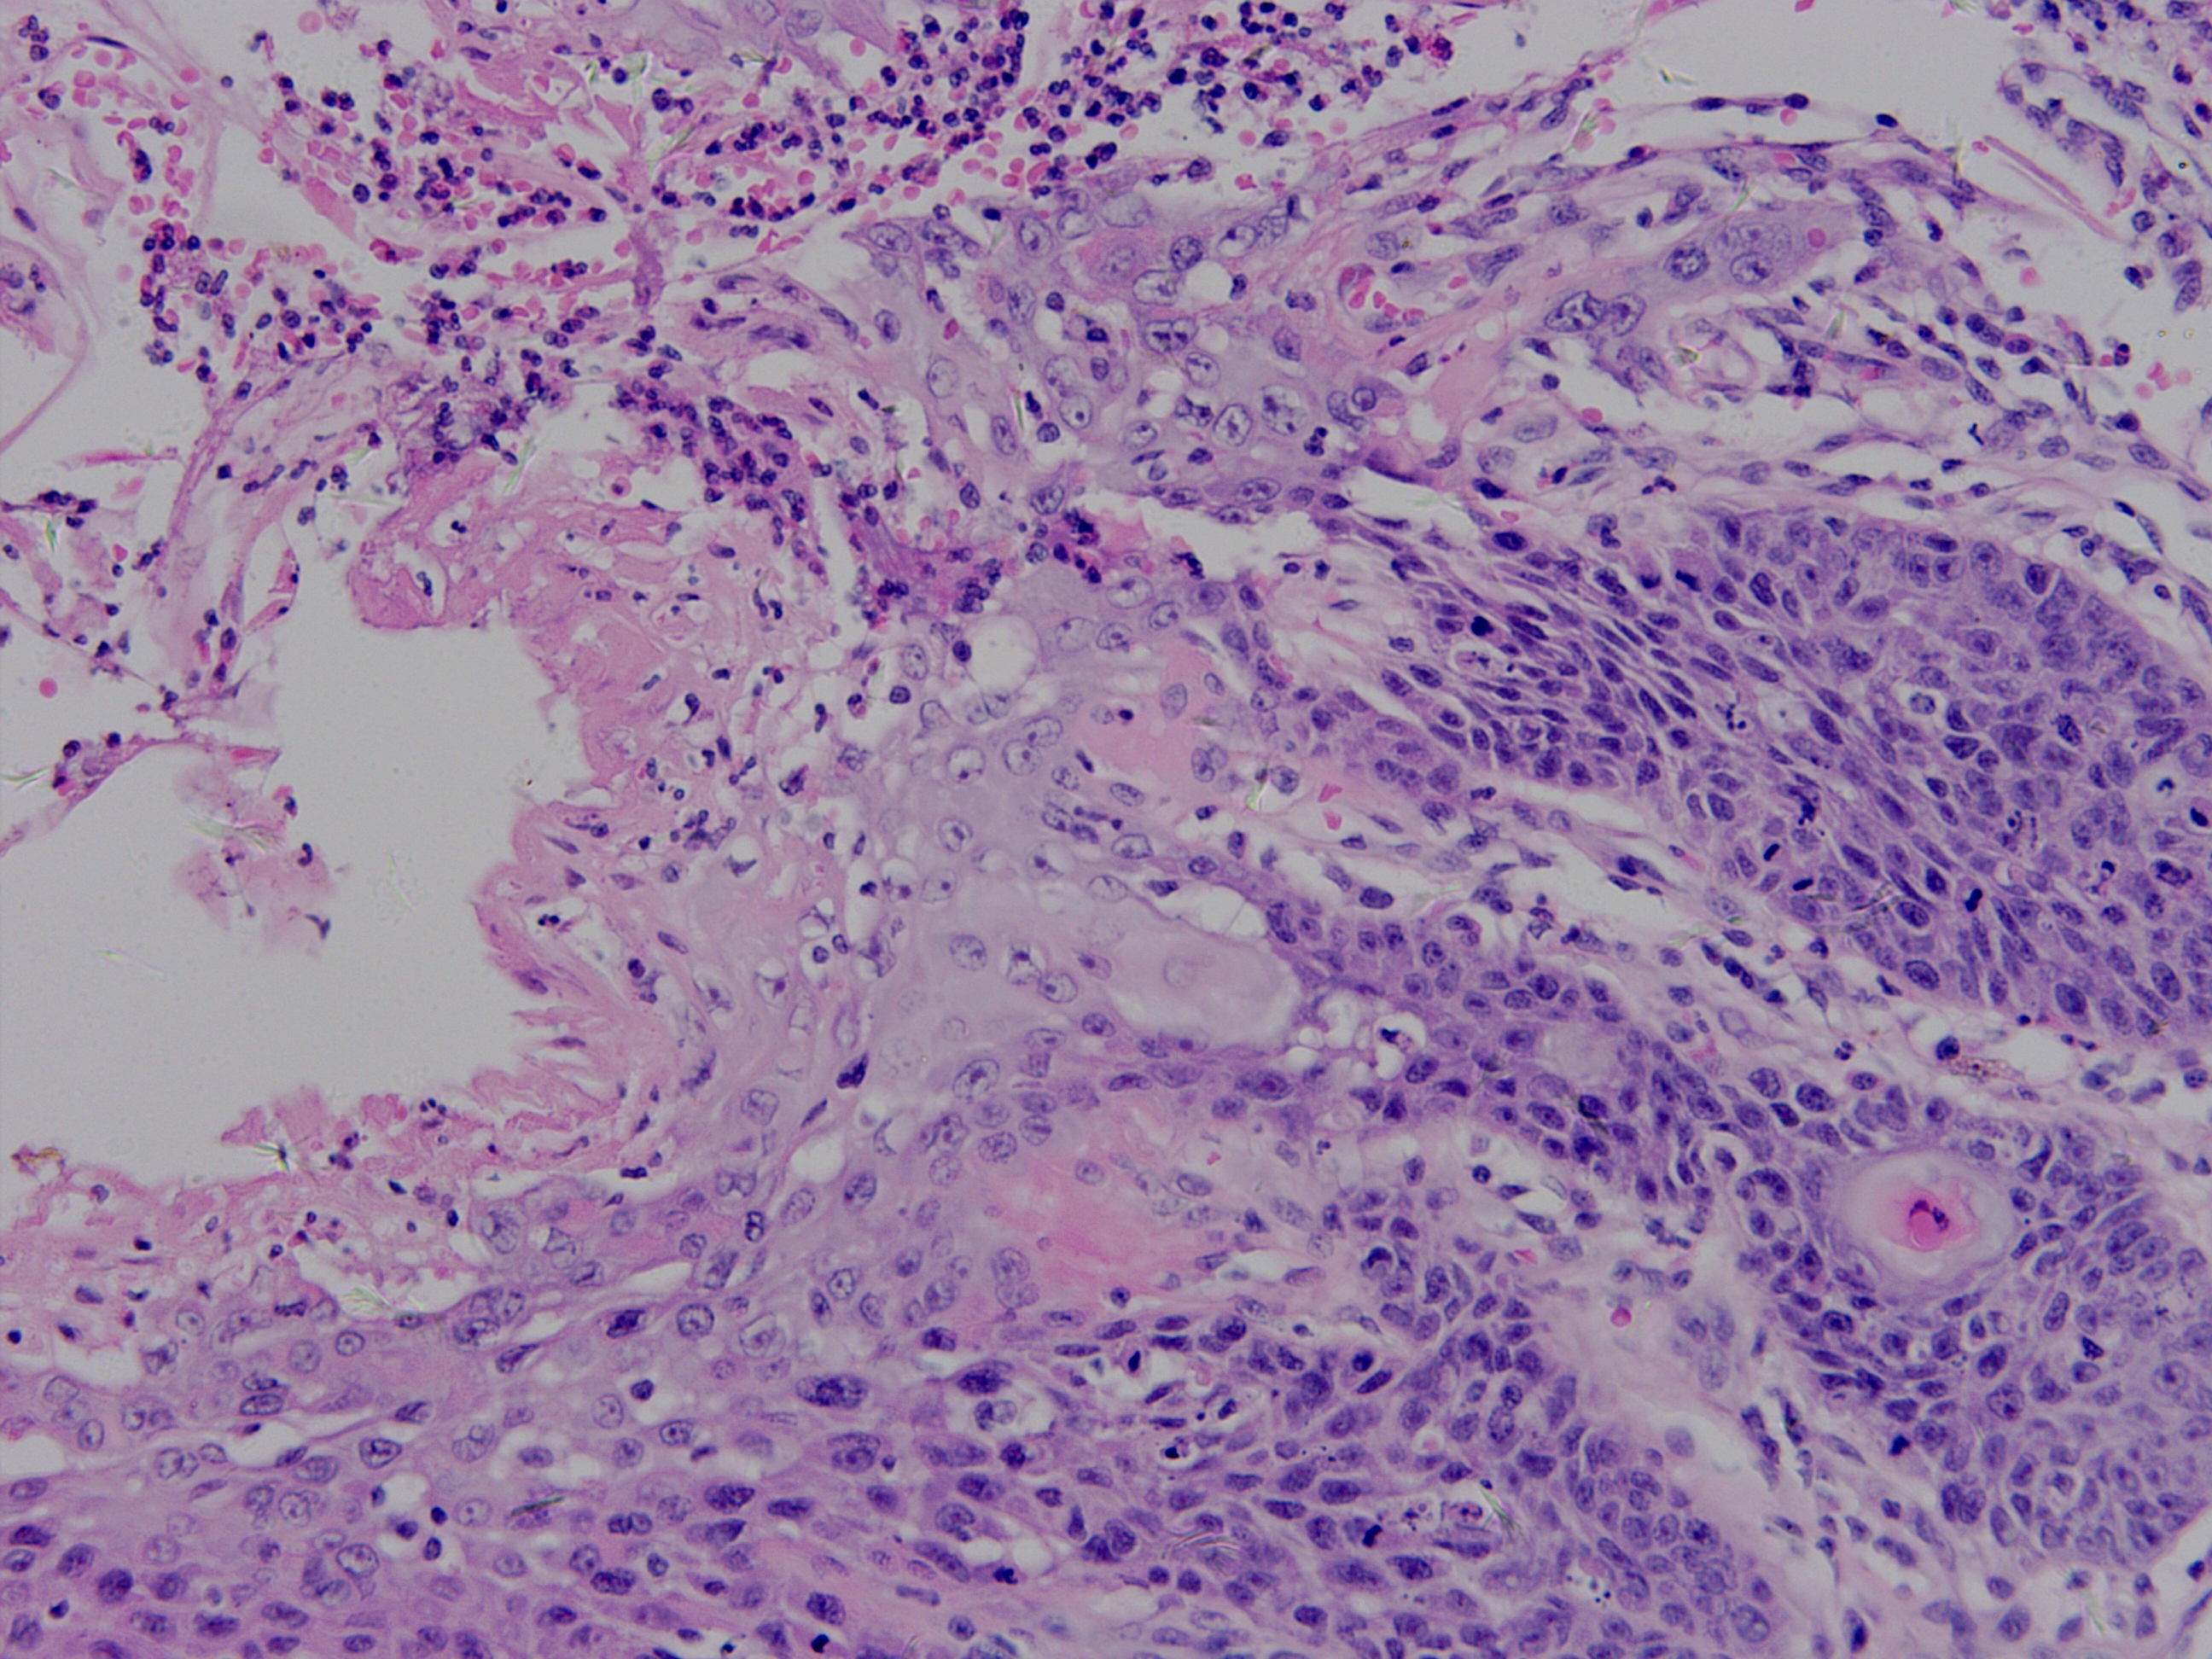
(H&E, 20x objective)
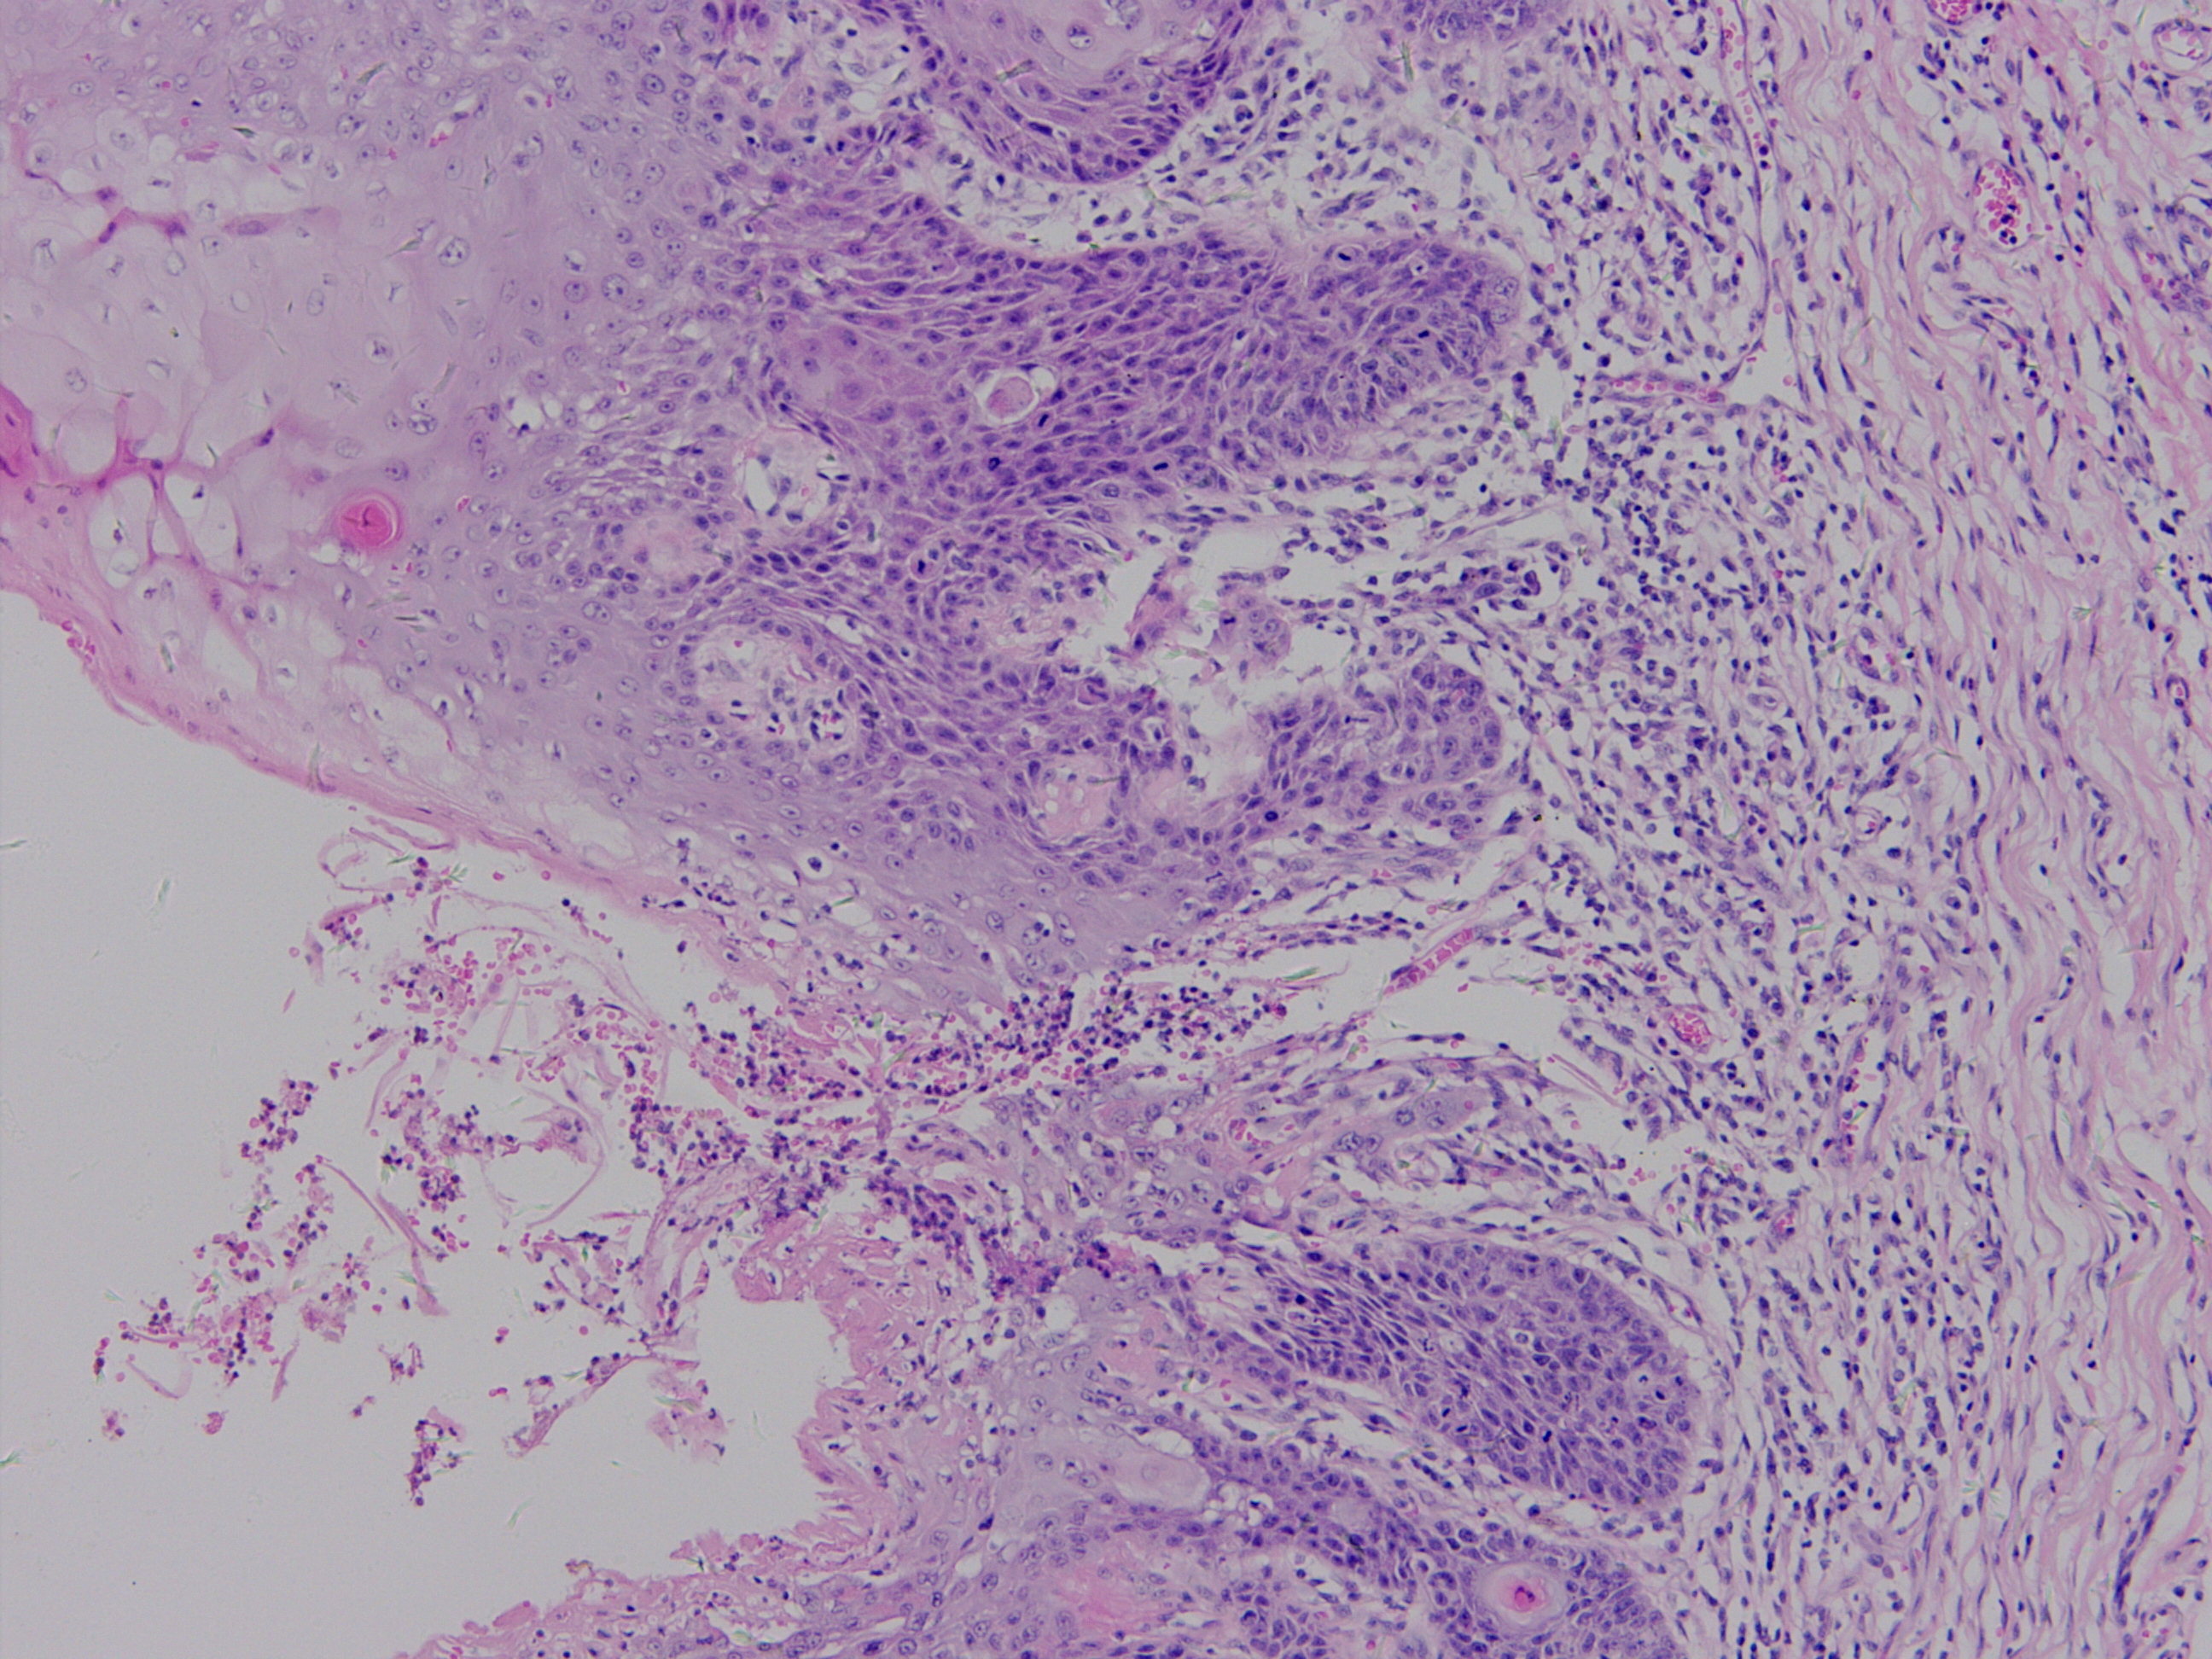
(H&E, 10x objective)
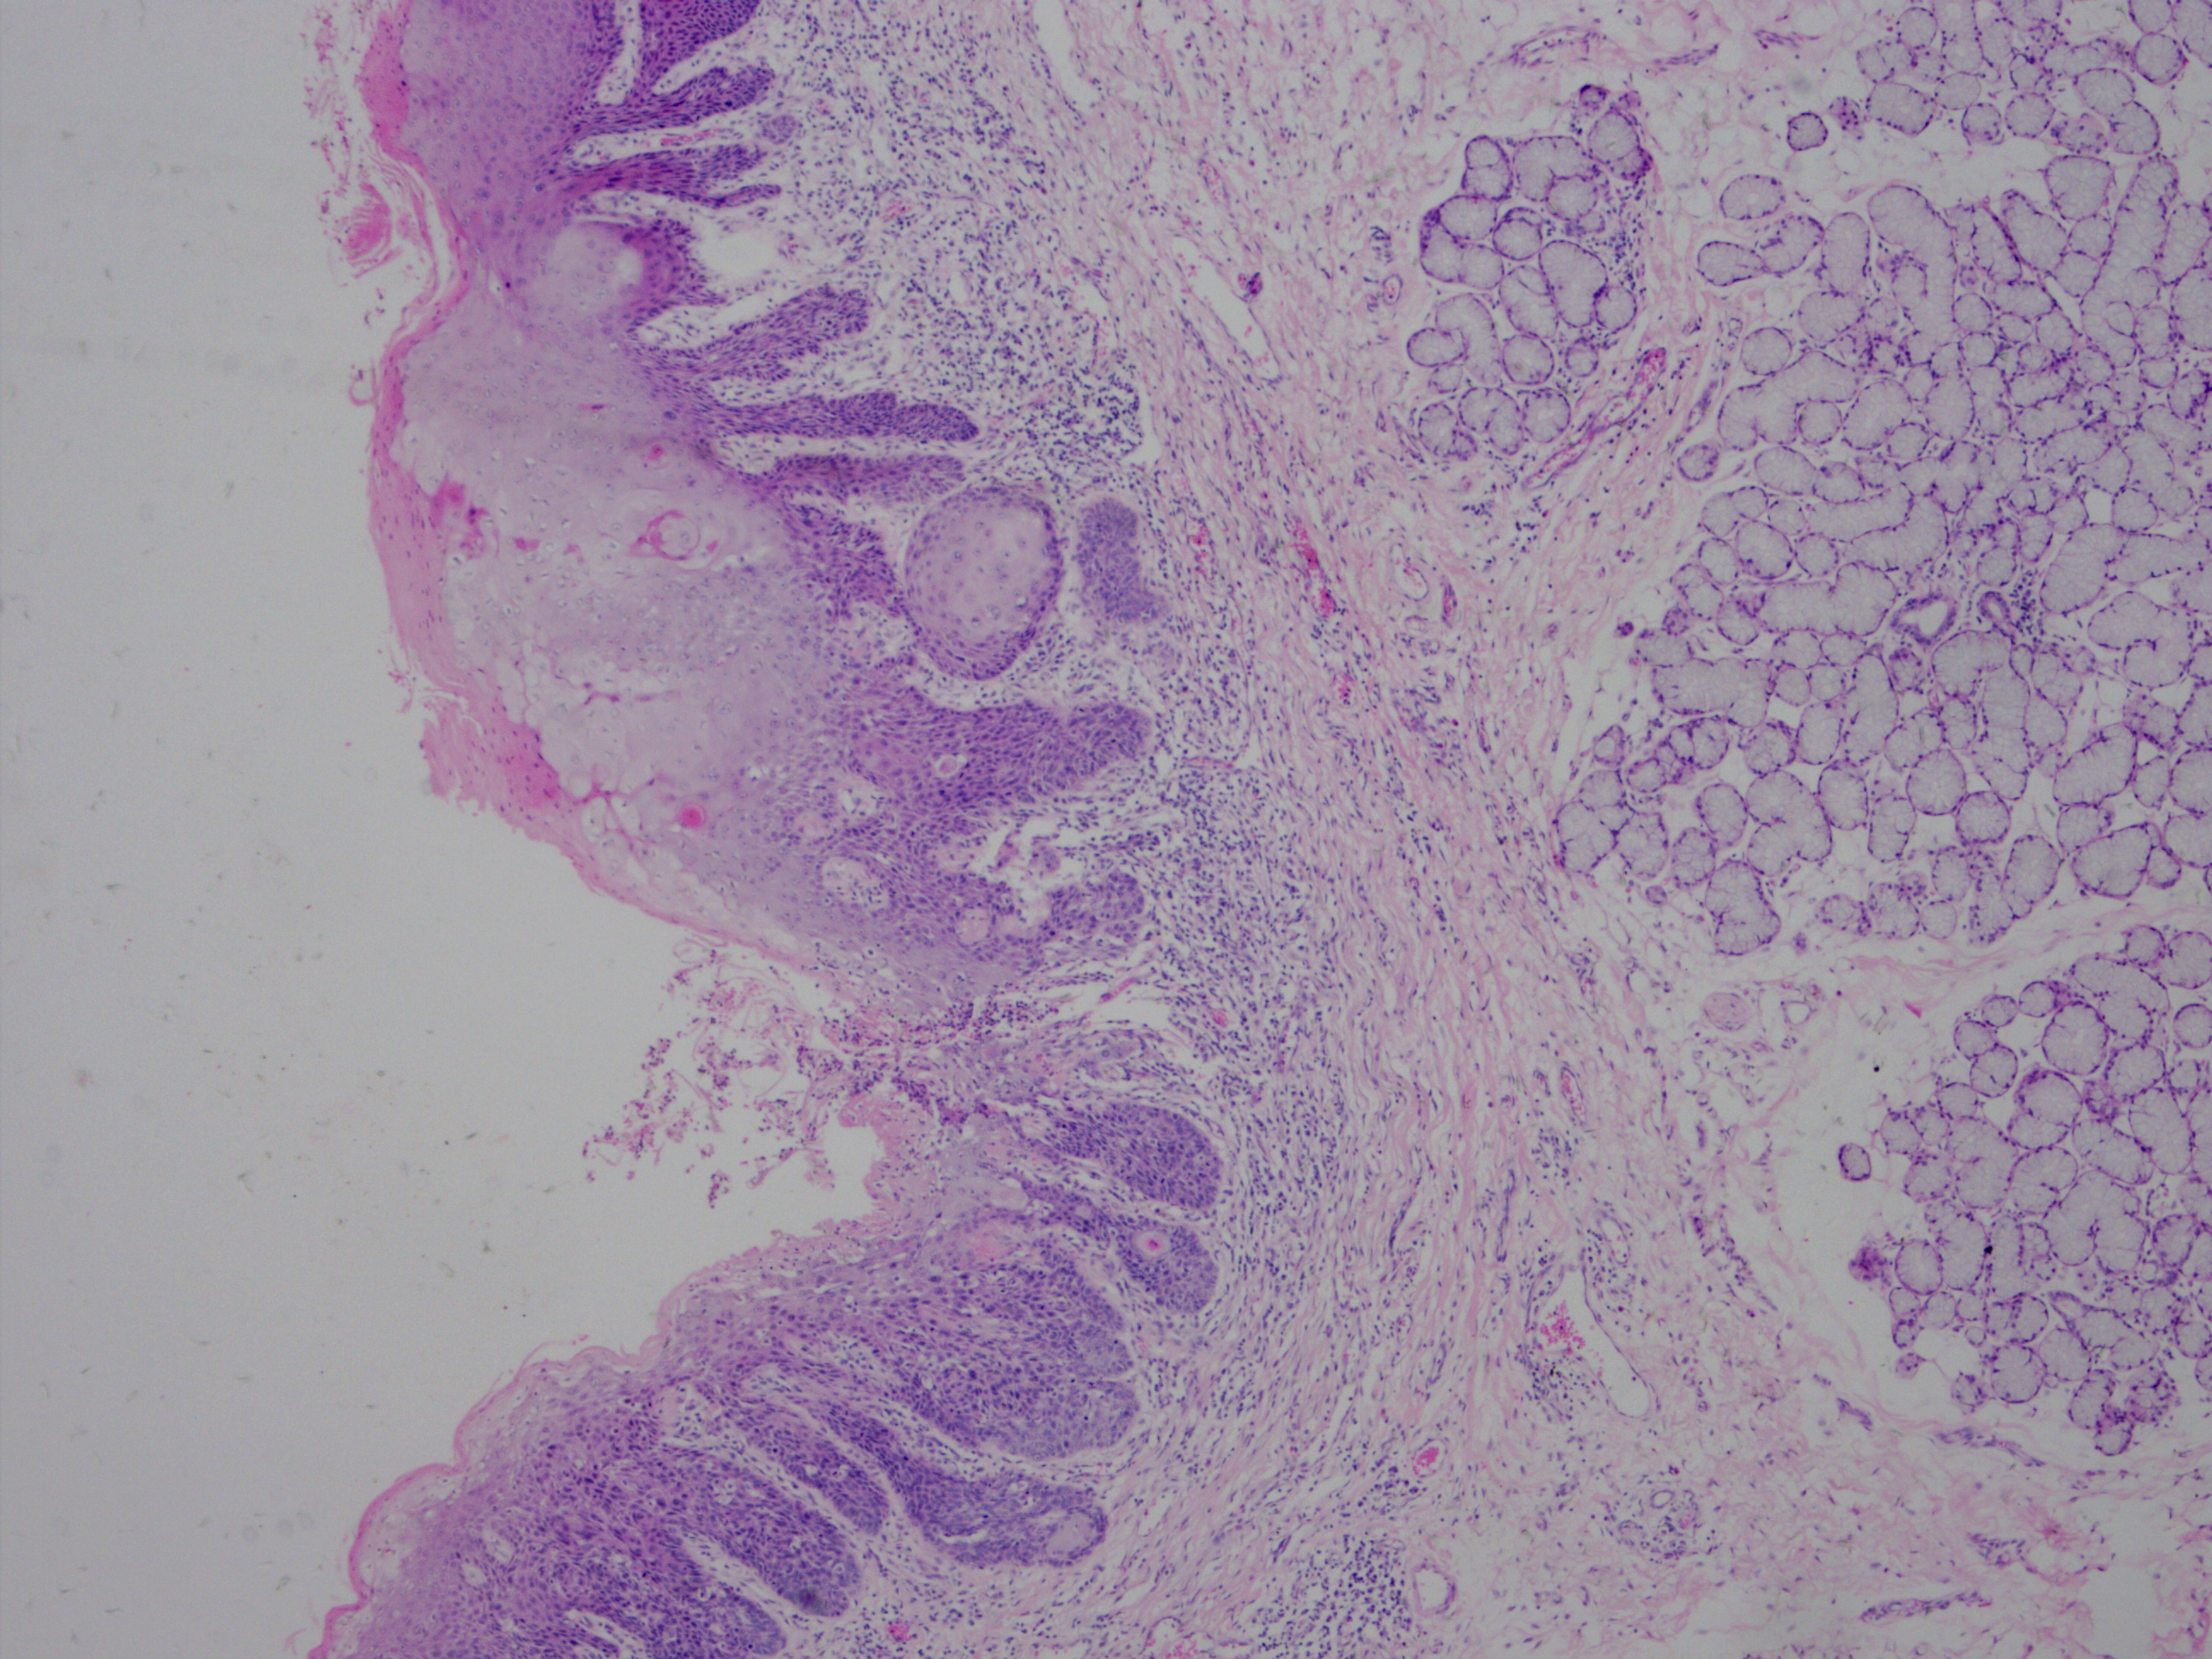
(H&E, 4x objective)
H&E section from the gingiva or jaw showing the central part of the tumor.
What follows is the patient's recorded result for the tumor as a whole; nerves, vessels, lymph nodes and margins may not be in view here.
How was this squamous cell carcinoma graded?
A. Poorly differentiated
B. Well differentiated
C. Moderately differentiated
Moderately differentiated (option C).
There is no record of perineural invasion, intravascular tumor emboli or lymph node metastasis. The record gives the surgical margin as clear of tumor.